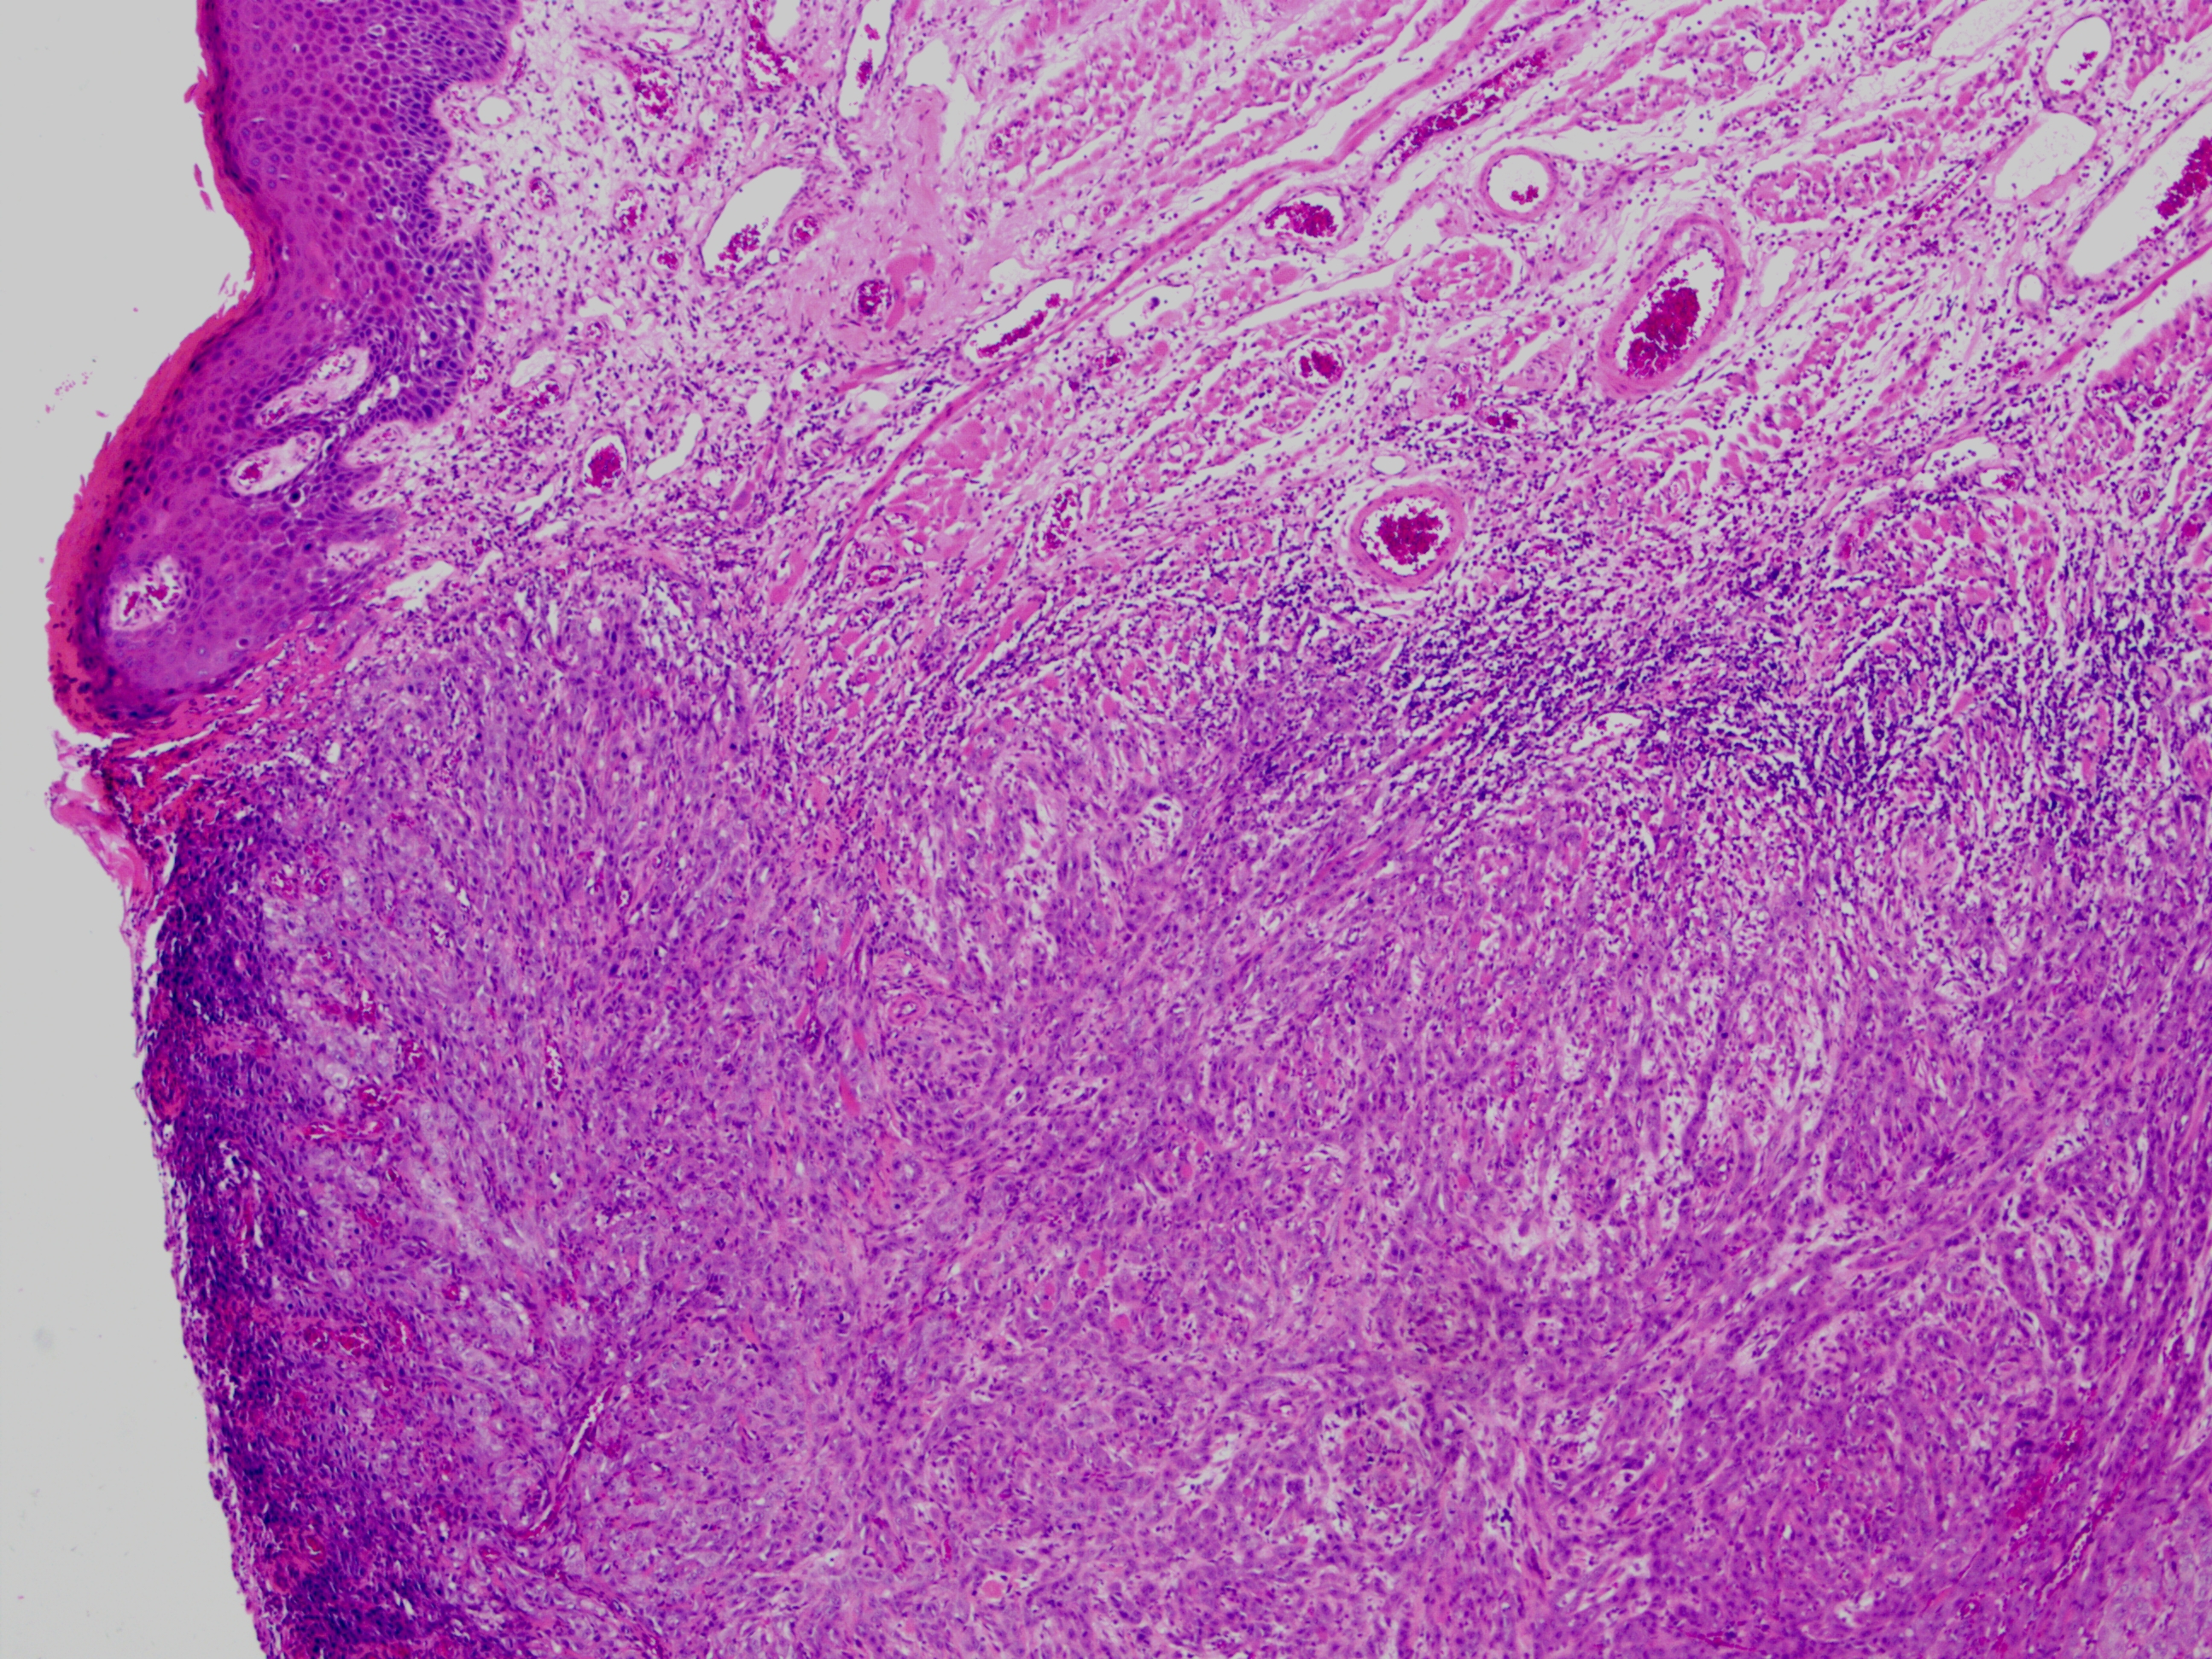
Image 1: H&E stain, total magnification 40×.
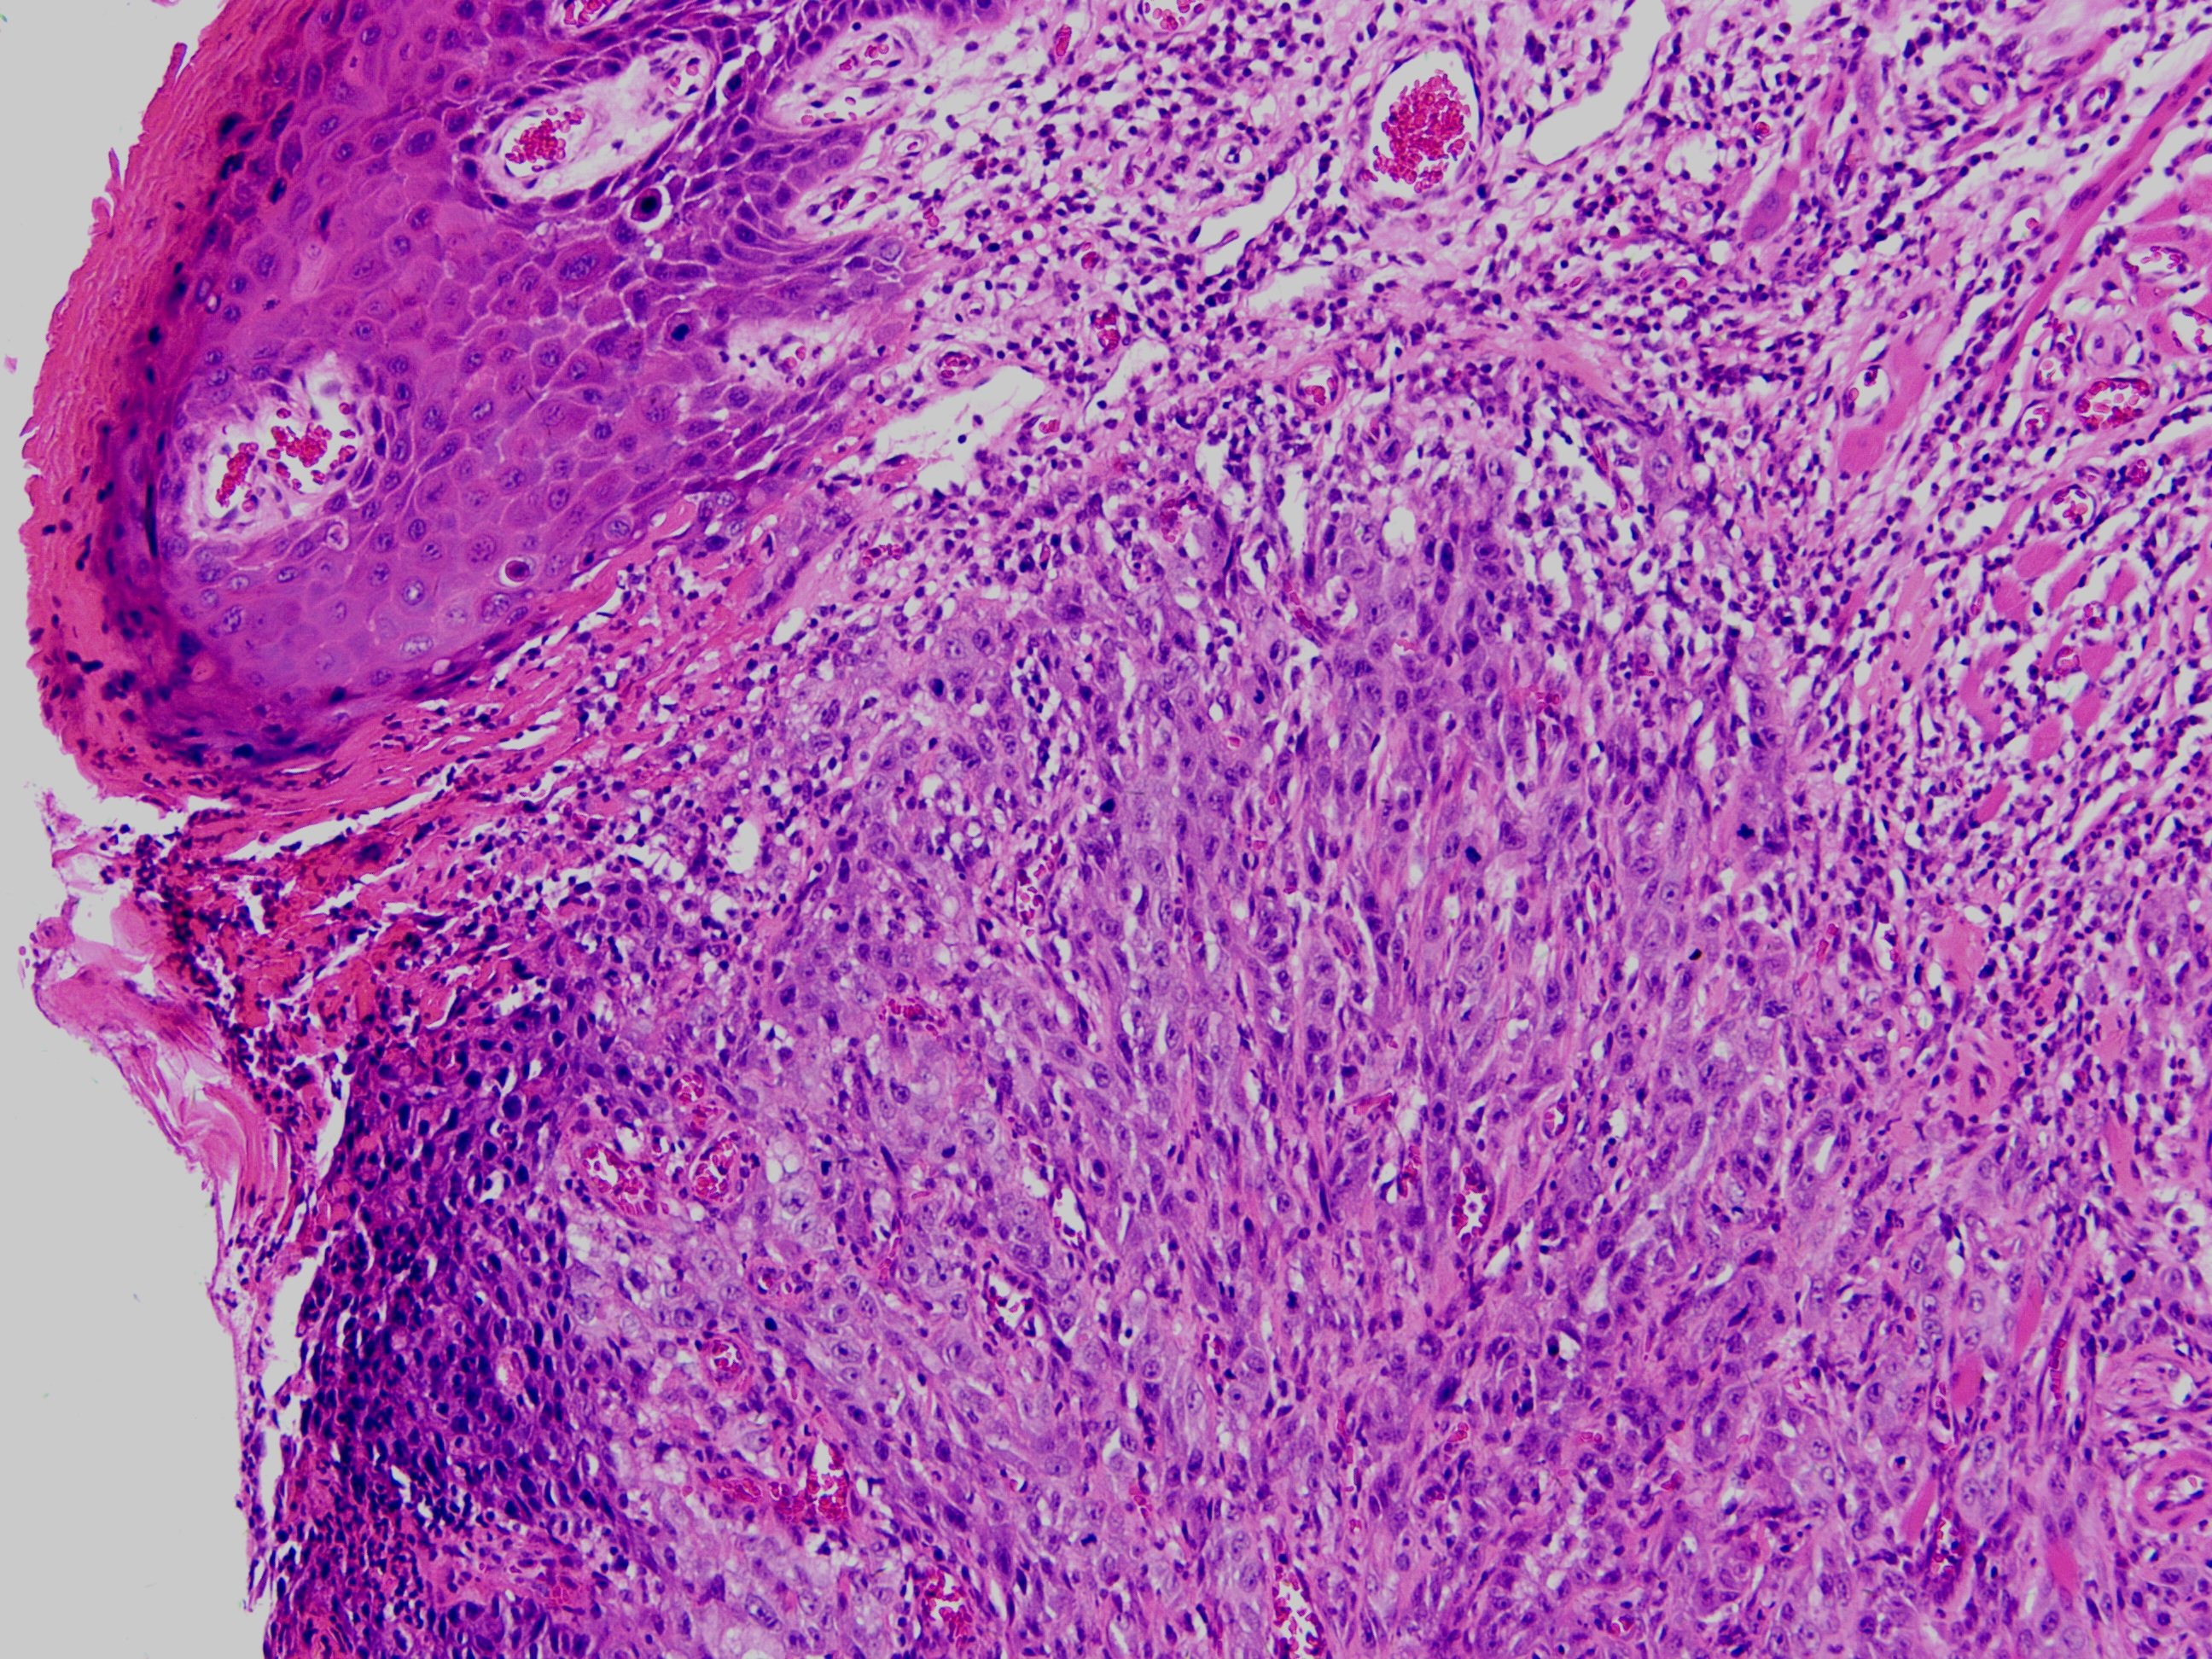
Image 2: H&E stain, total magnification 100×.
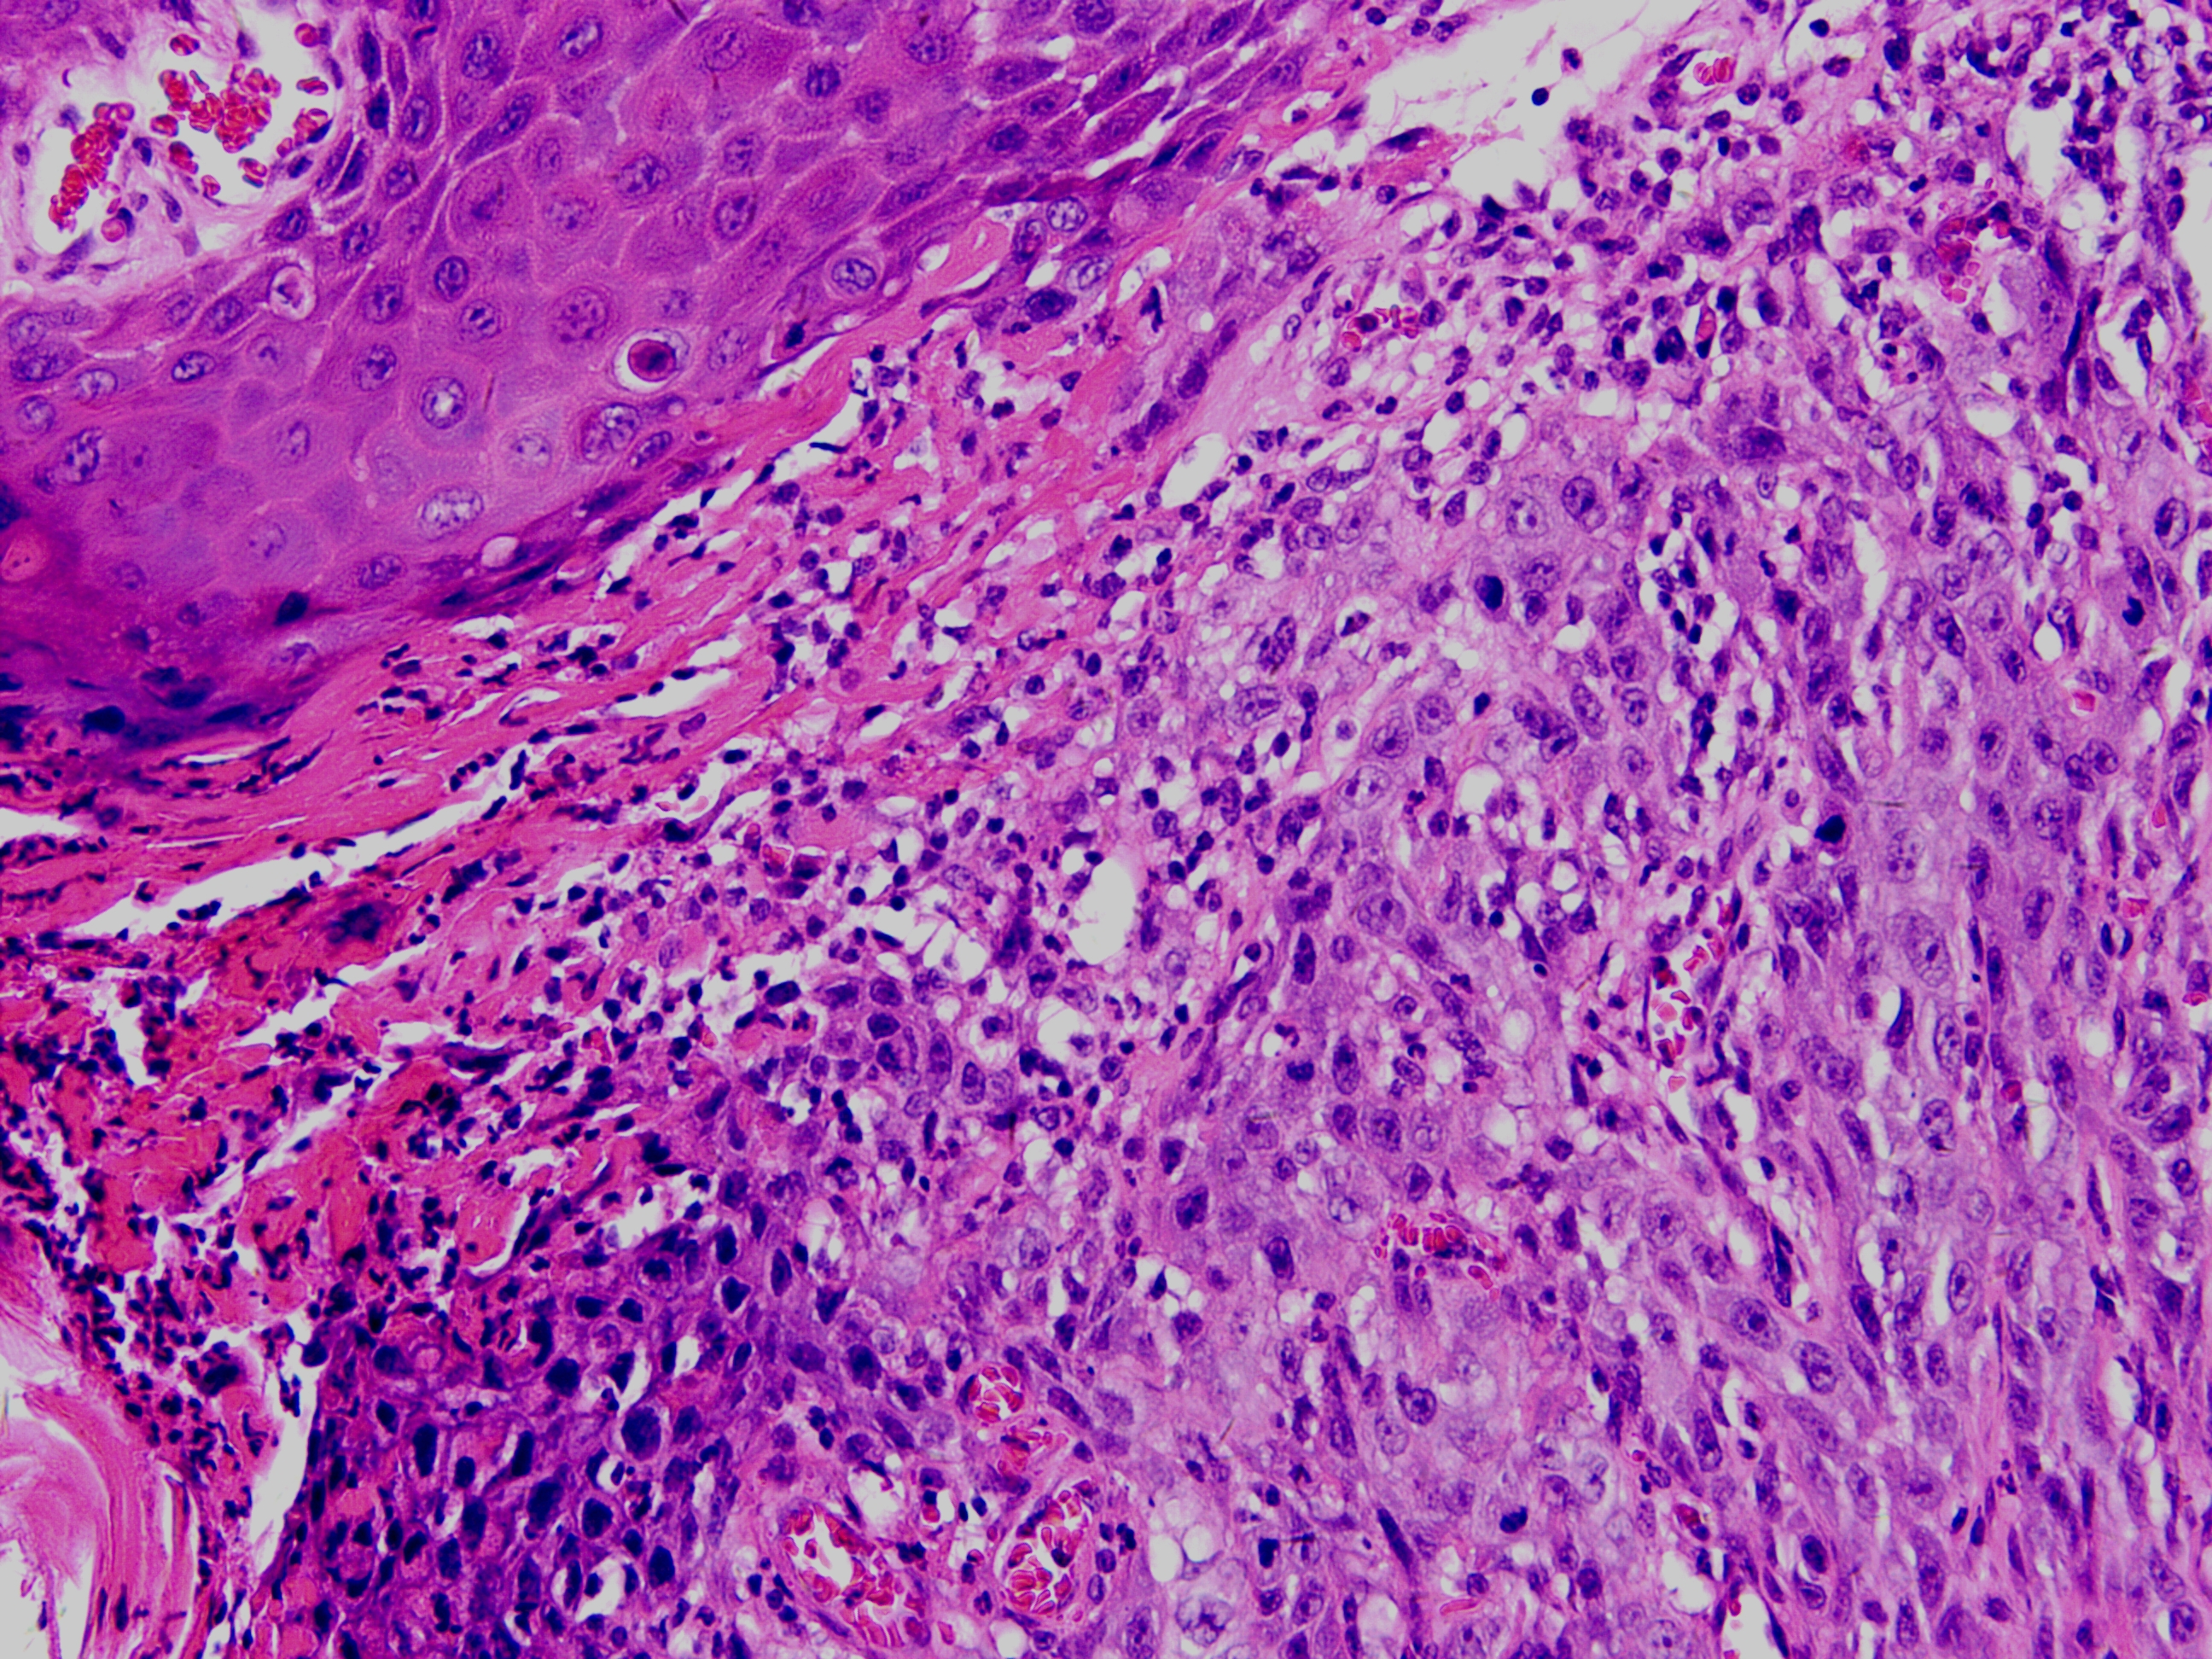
Image 3: H&E stain, total magnification 200×.
Histology of a lesion of the tongue (H&E). The pathologist photographed the lesion.
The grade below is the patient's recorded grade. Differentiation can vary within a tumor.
The recorded diagnosis is moderately differentiated squamous cell carcinoma of the tongue.